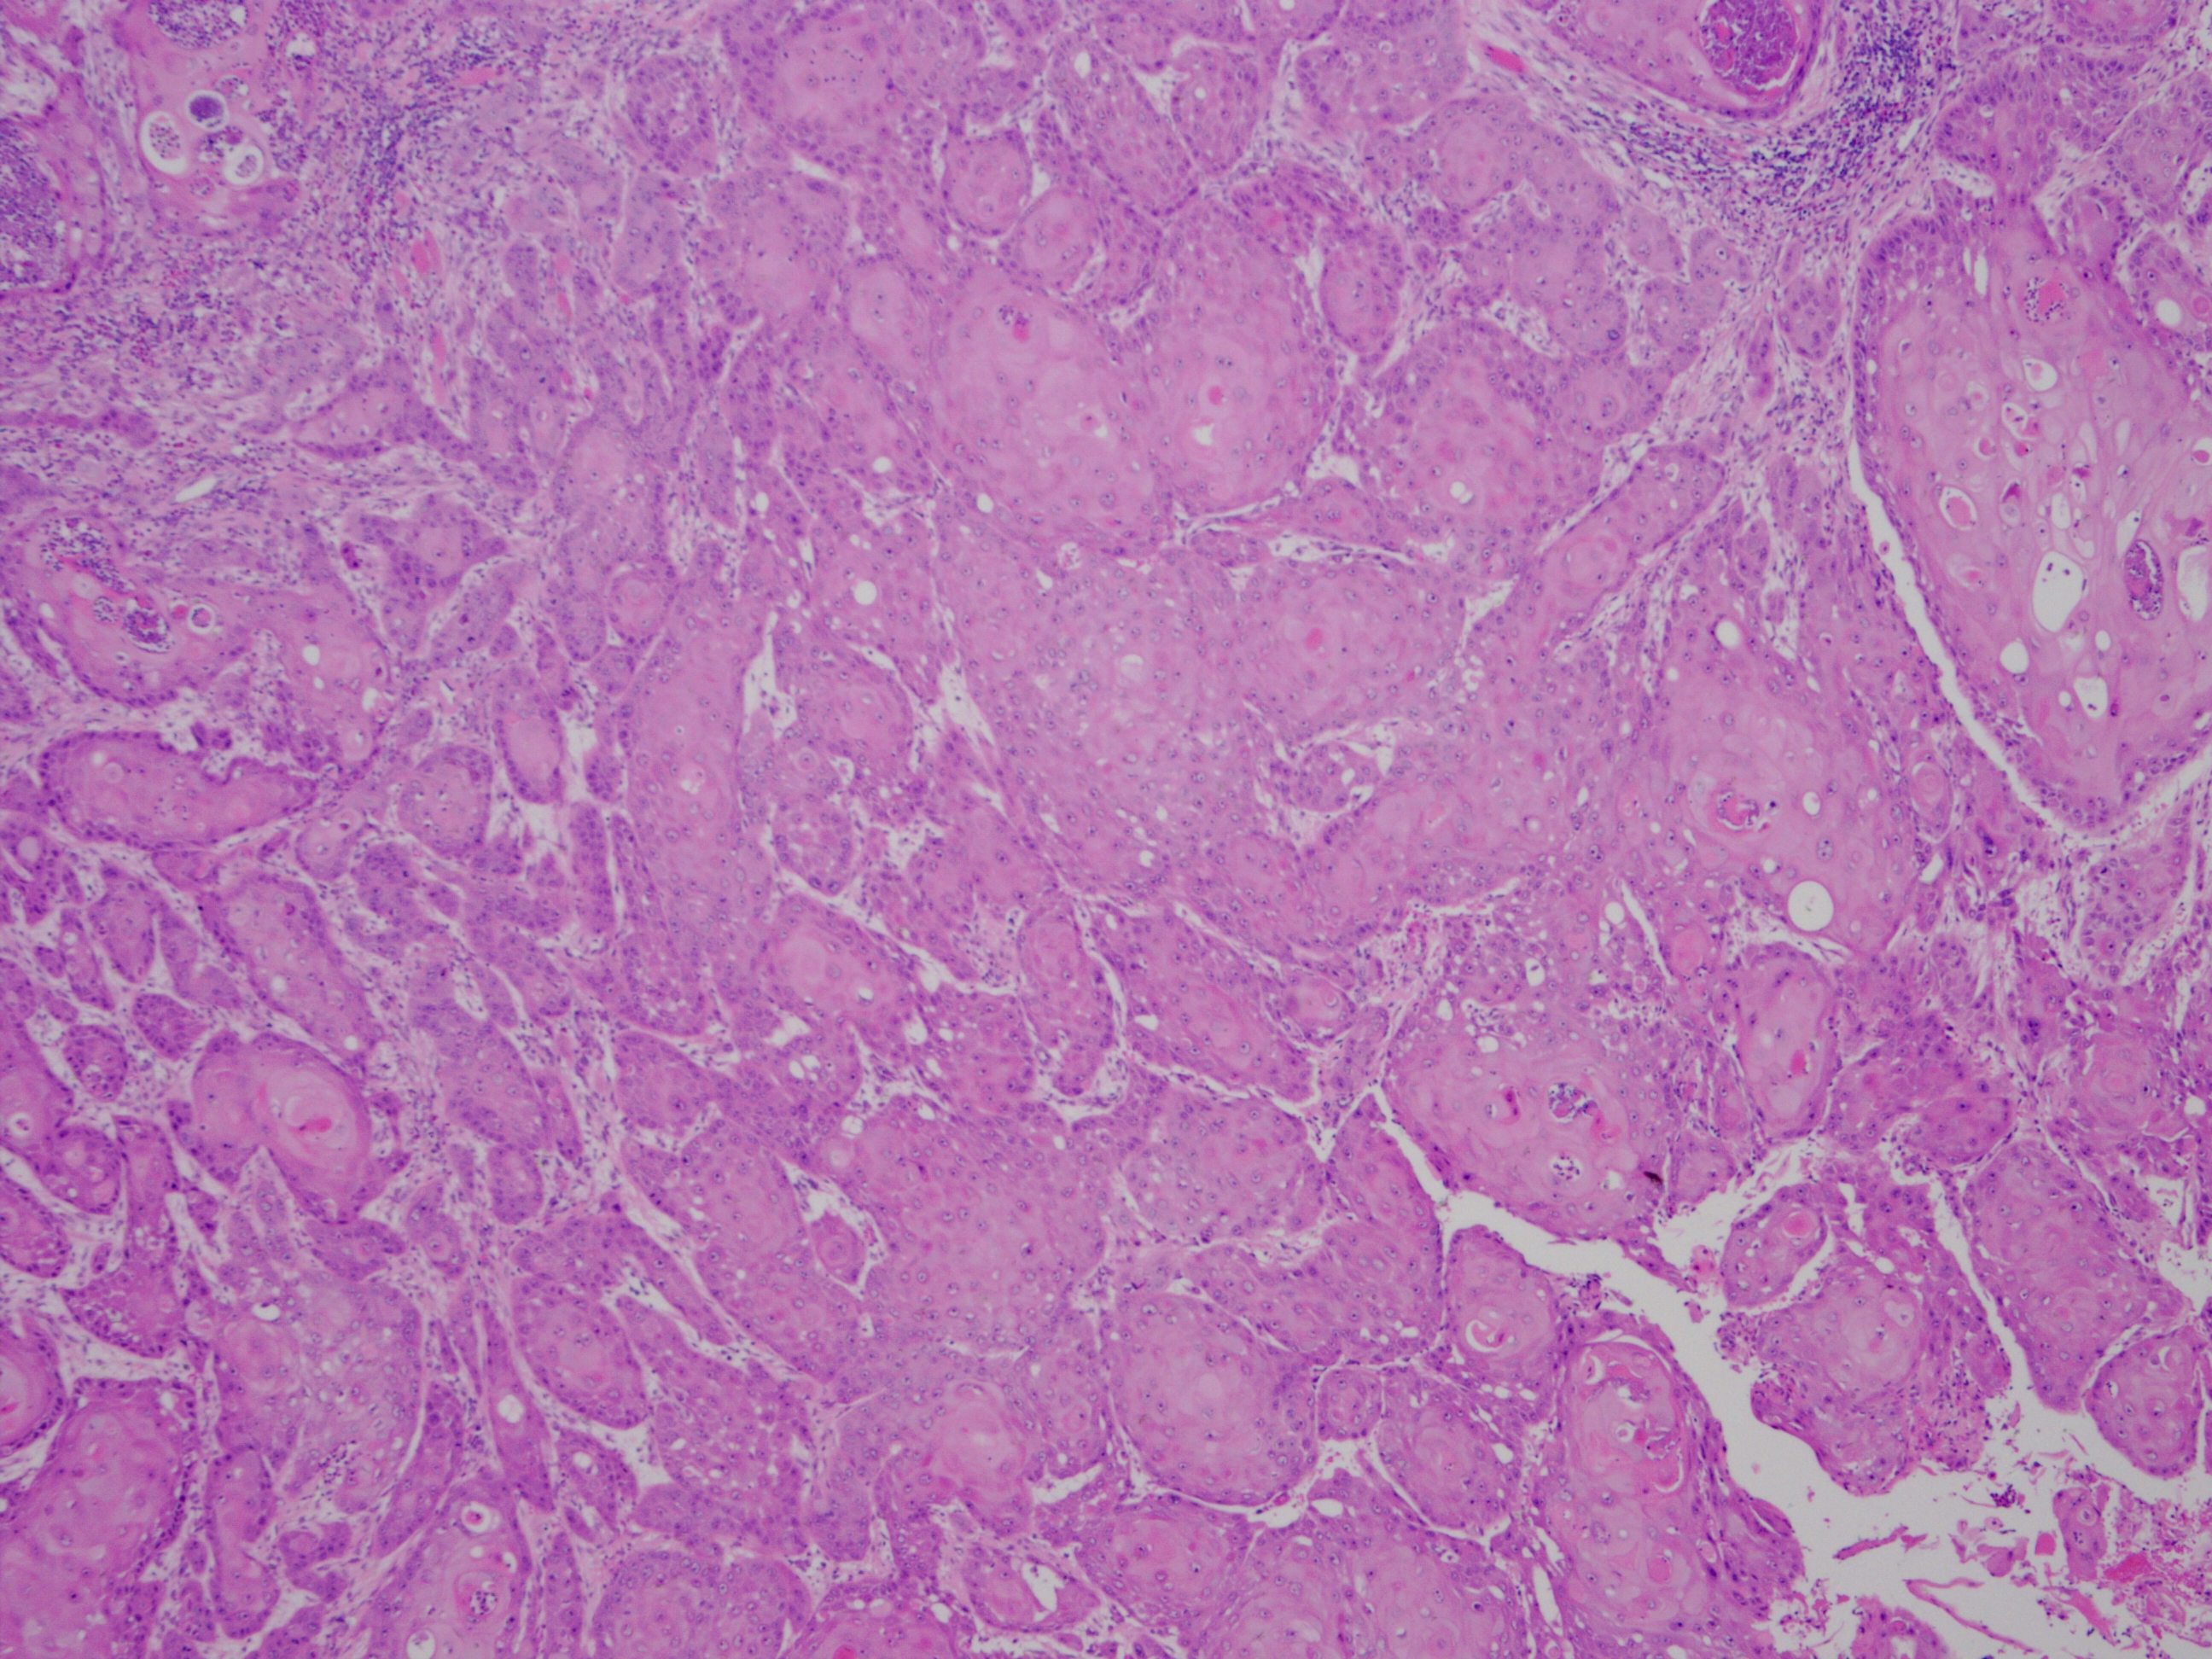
Image 1: H&E stain, original magnification ×40.
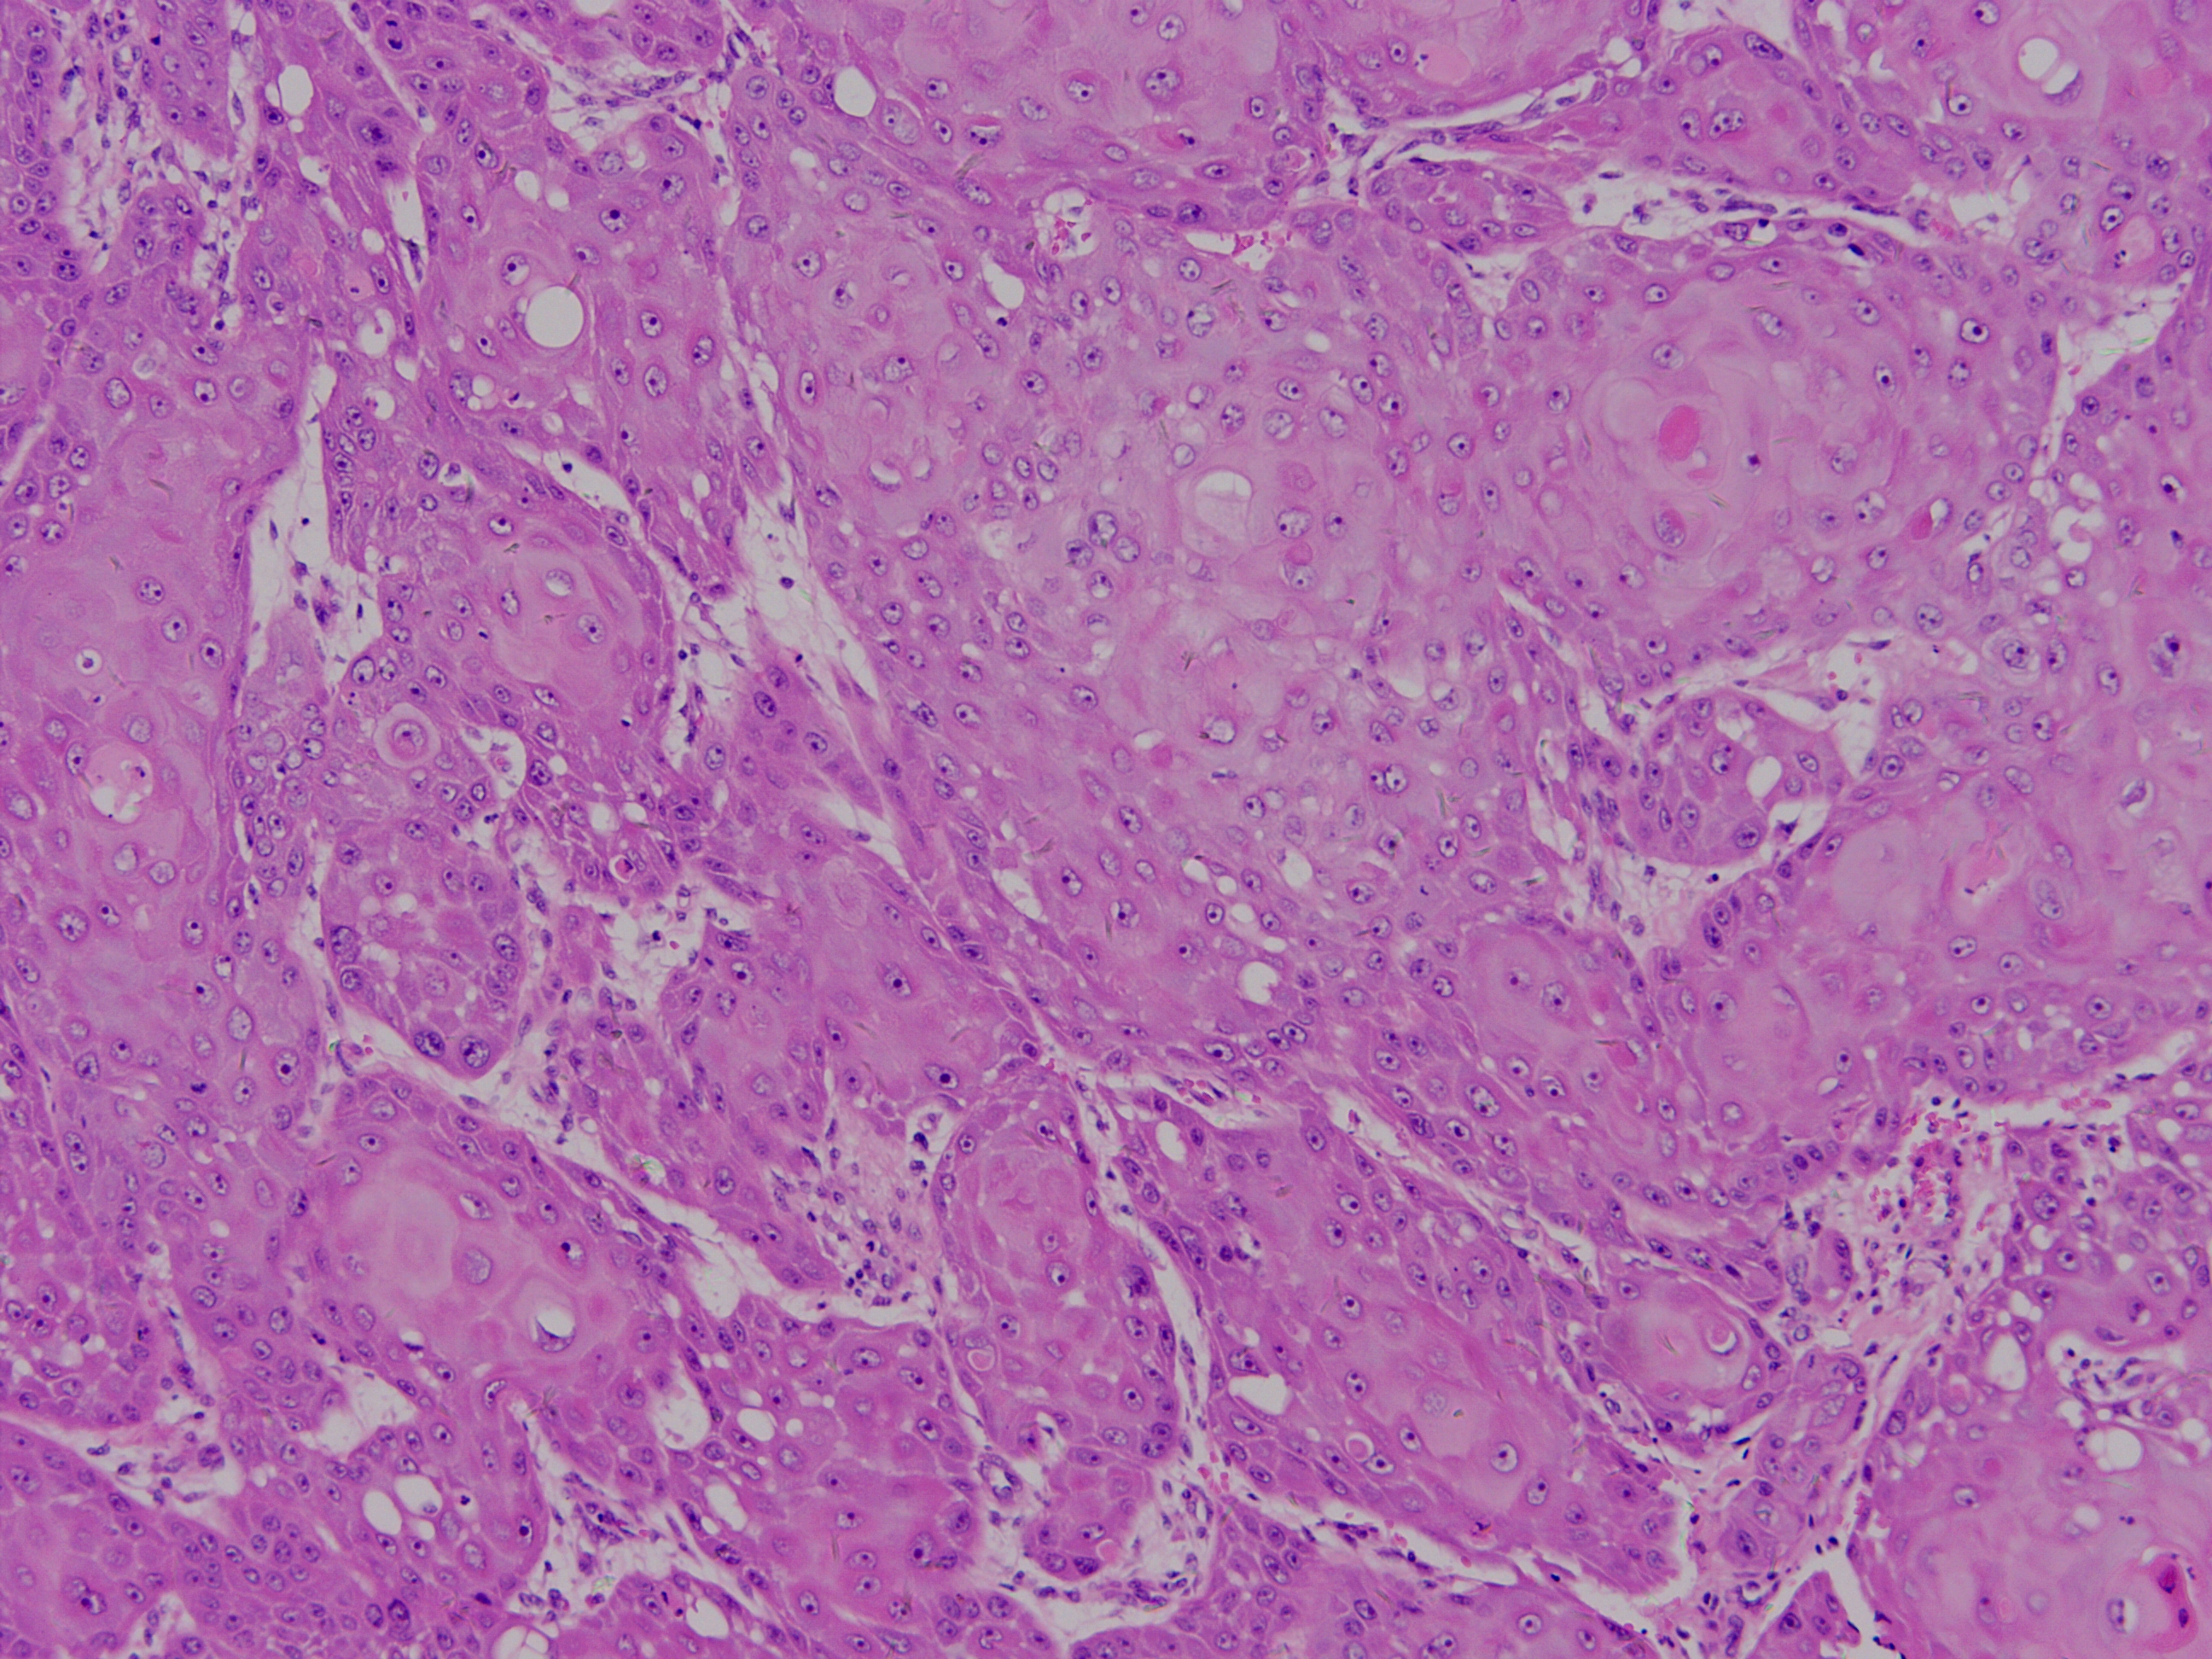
Image 2: H&E stain, original magnification ×100.
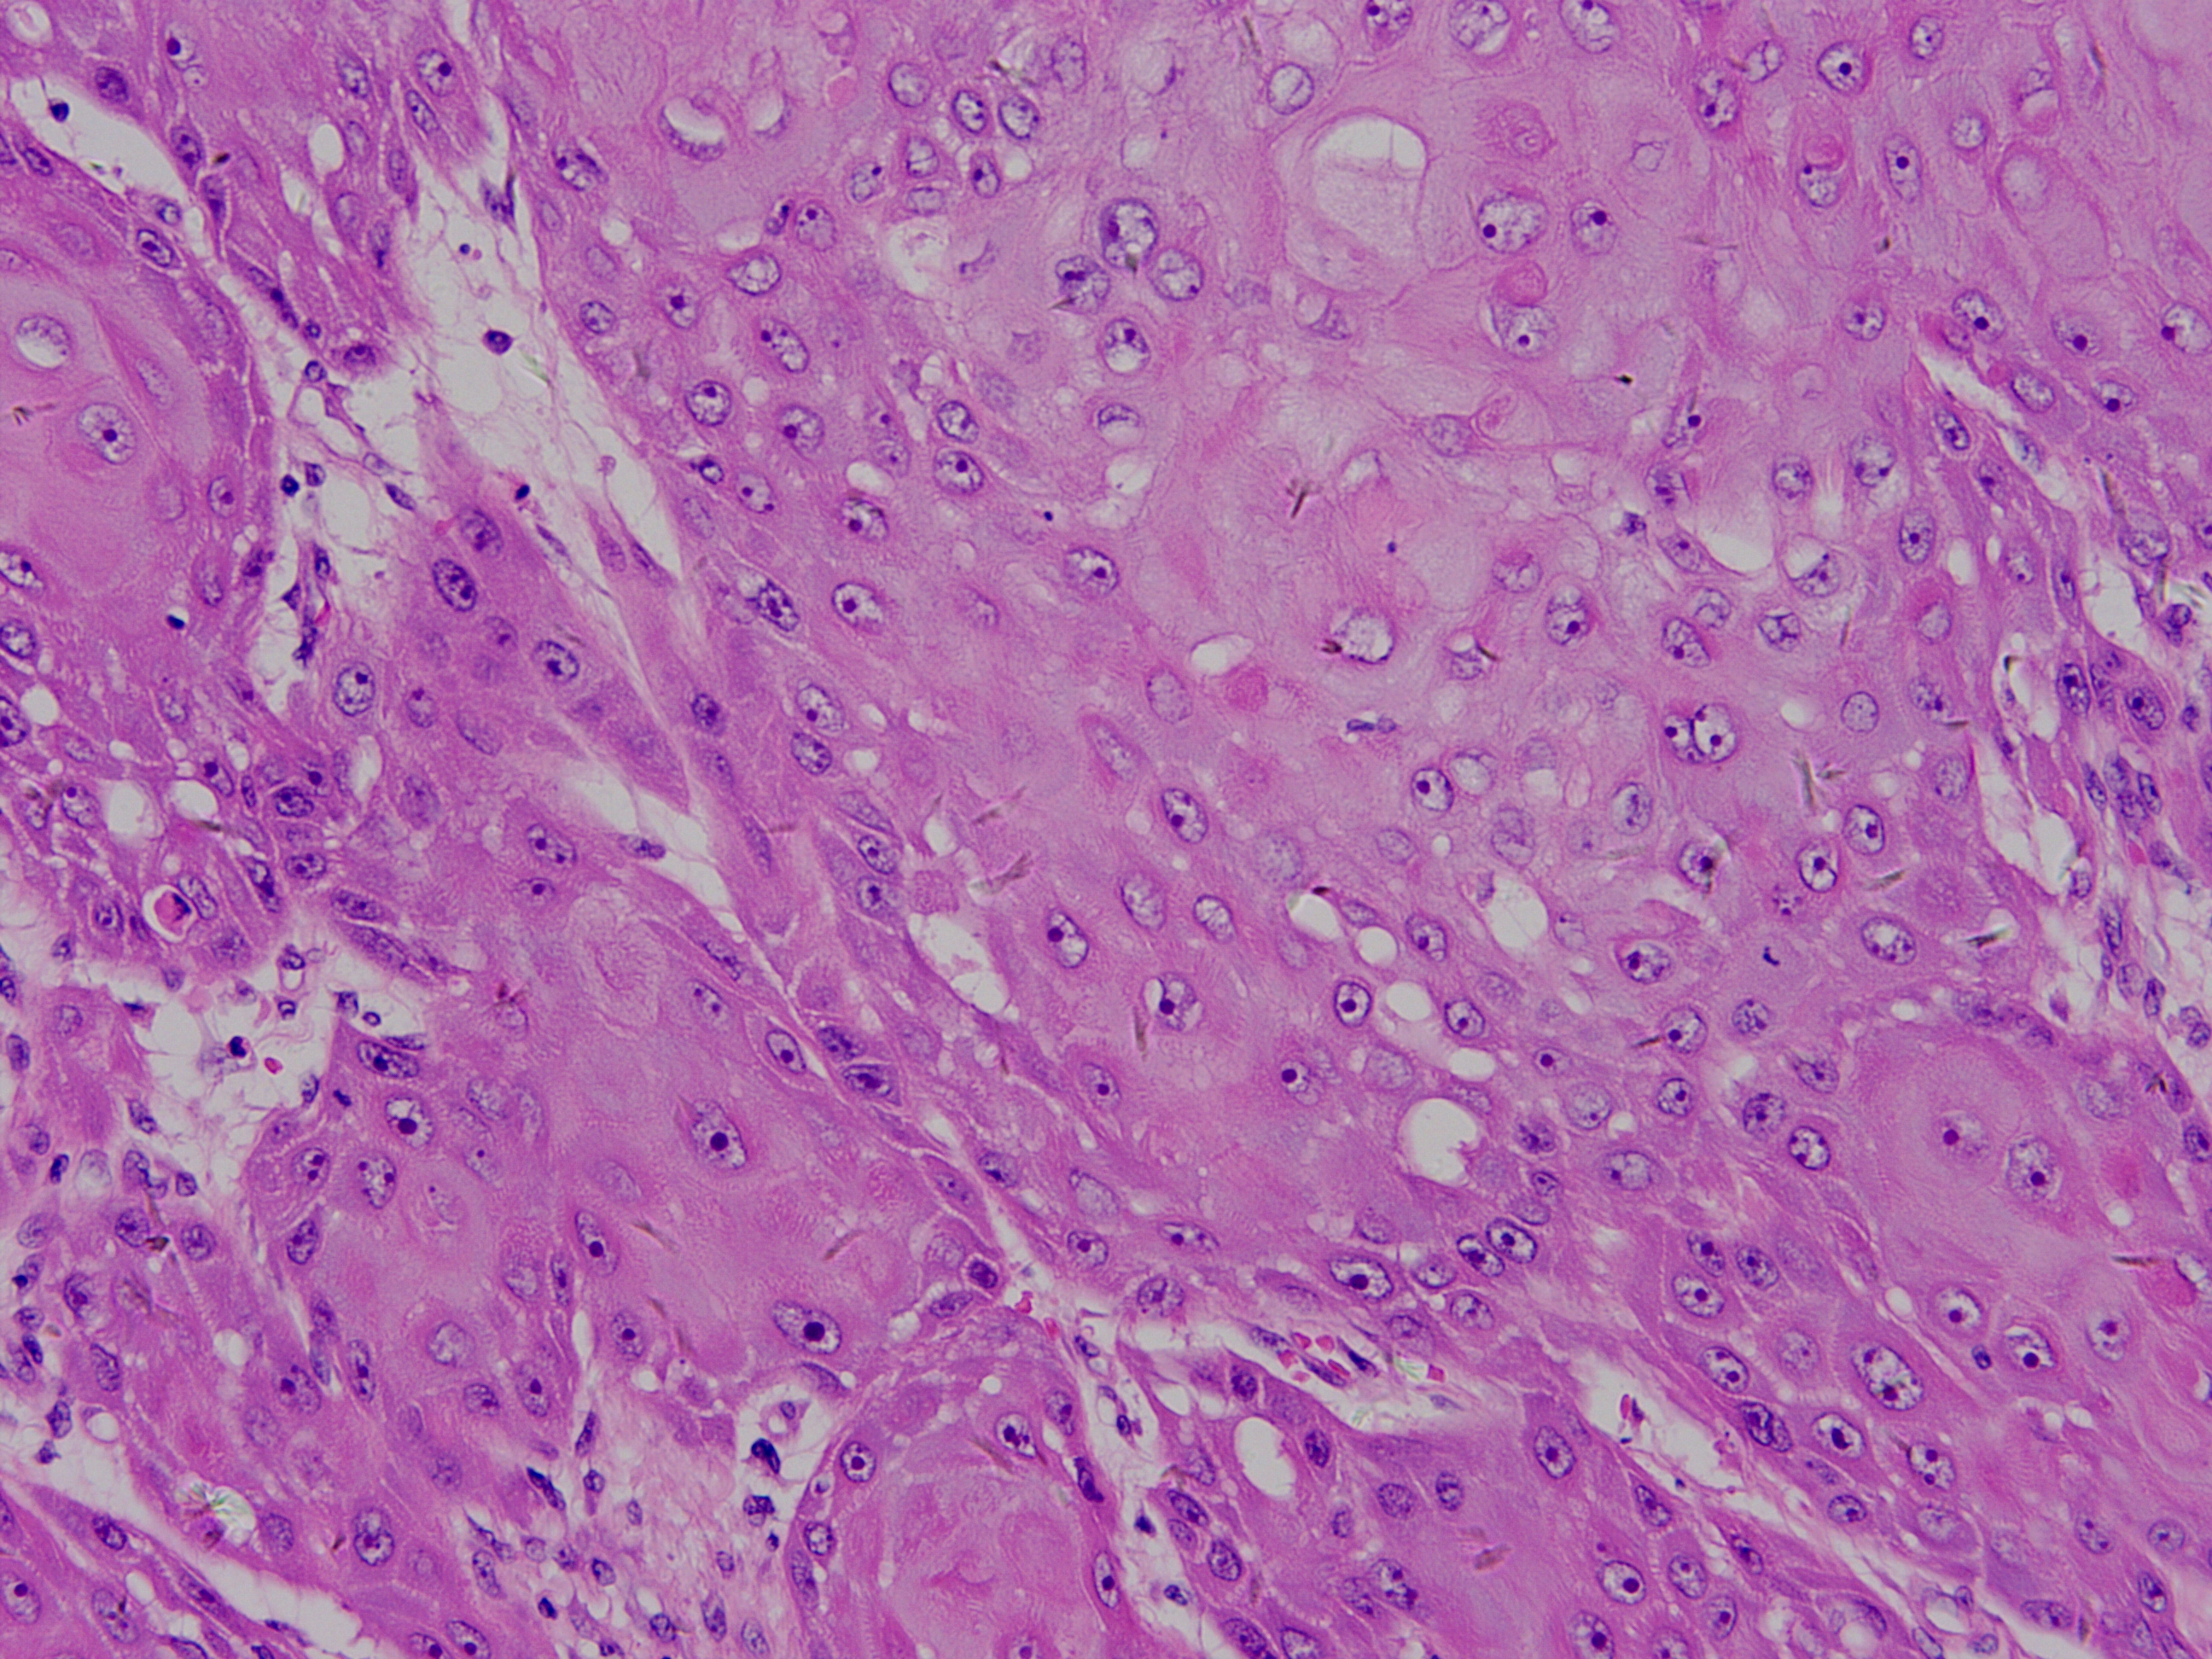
Image 3: H&E stain, original magnification ×200.
H&E section from the tongue showing the center of the lesion.
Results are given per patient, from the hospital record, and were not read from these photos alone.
Diagnosis: squamous cell carcinoma
Tumor differentiation: well differentiated
Intravascular tumor emboli: not recorded
Perineural invasion: not recorded
Metastasis to head and neck lymph nodes: not recorded
Resection margin: clear of tumor